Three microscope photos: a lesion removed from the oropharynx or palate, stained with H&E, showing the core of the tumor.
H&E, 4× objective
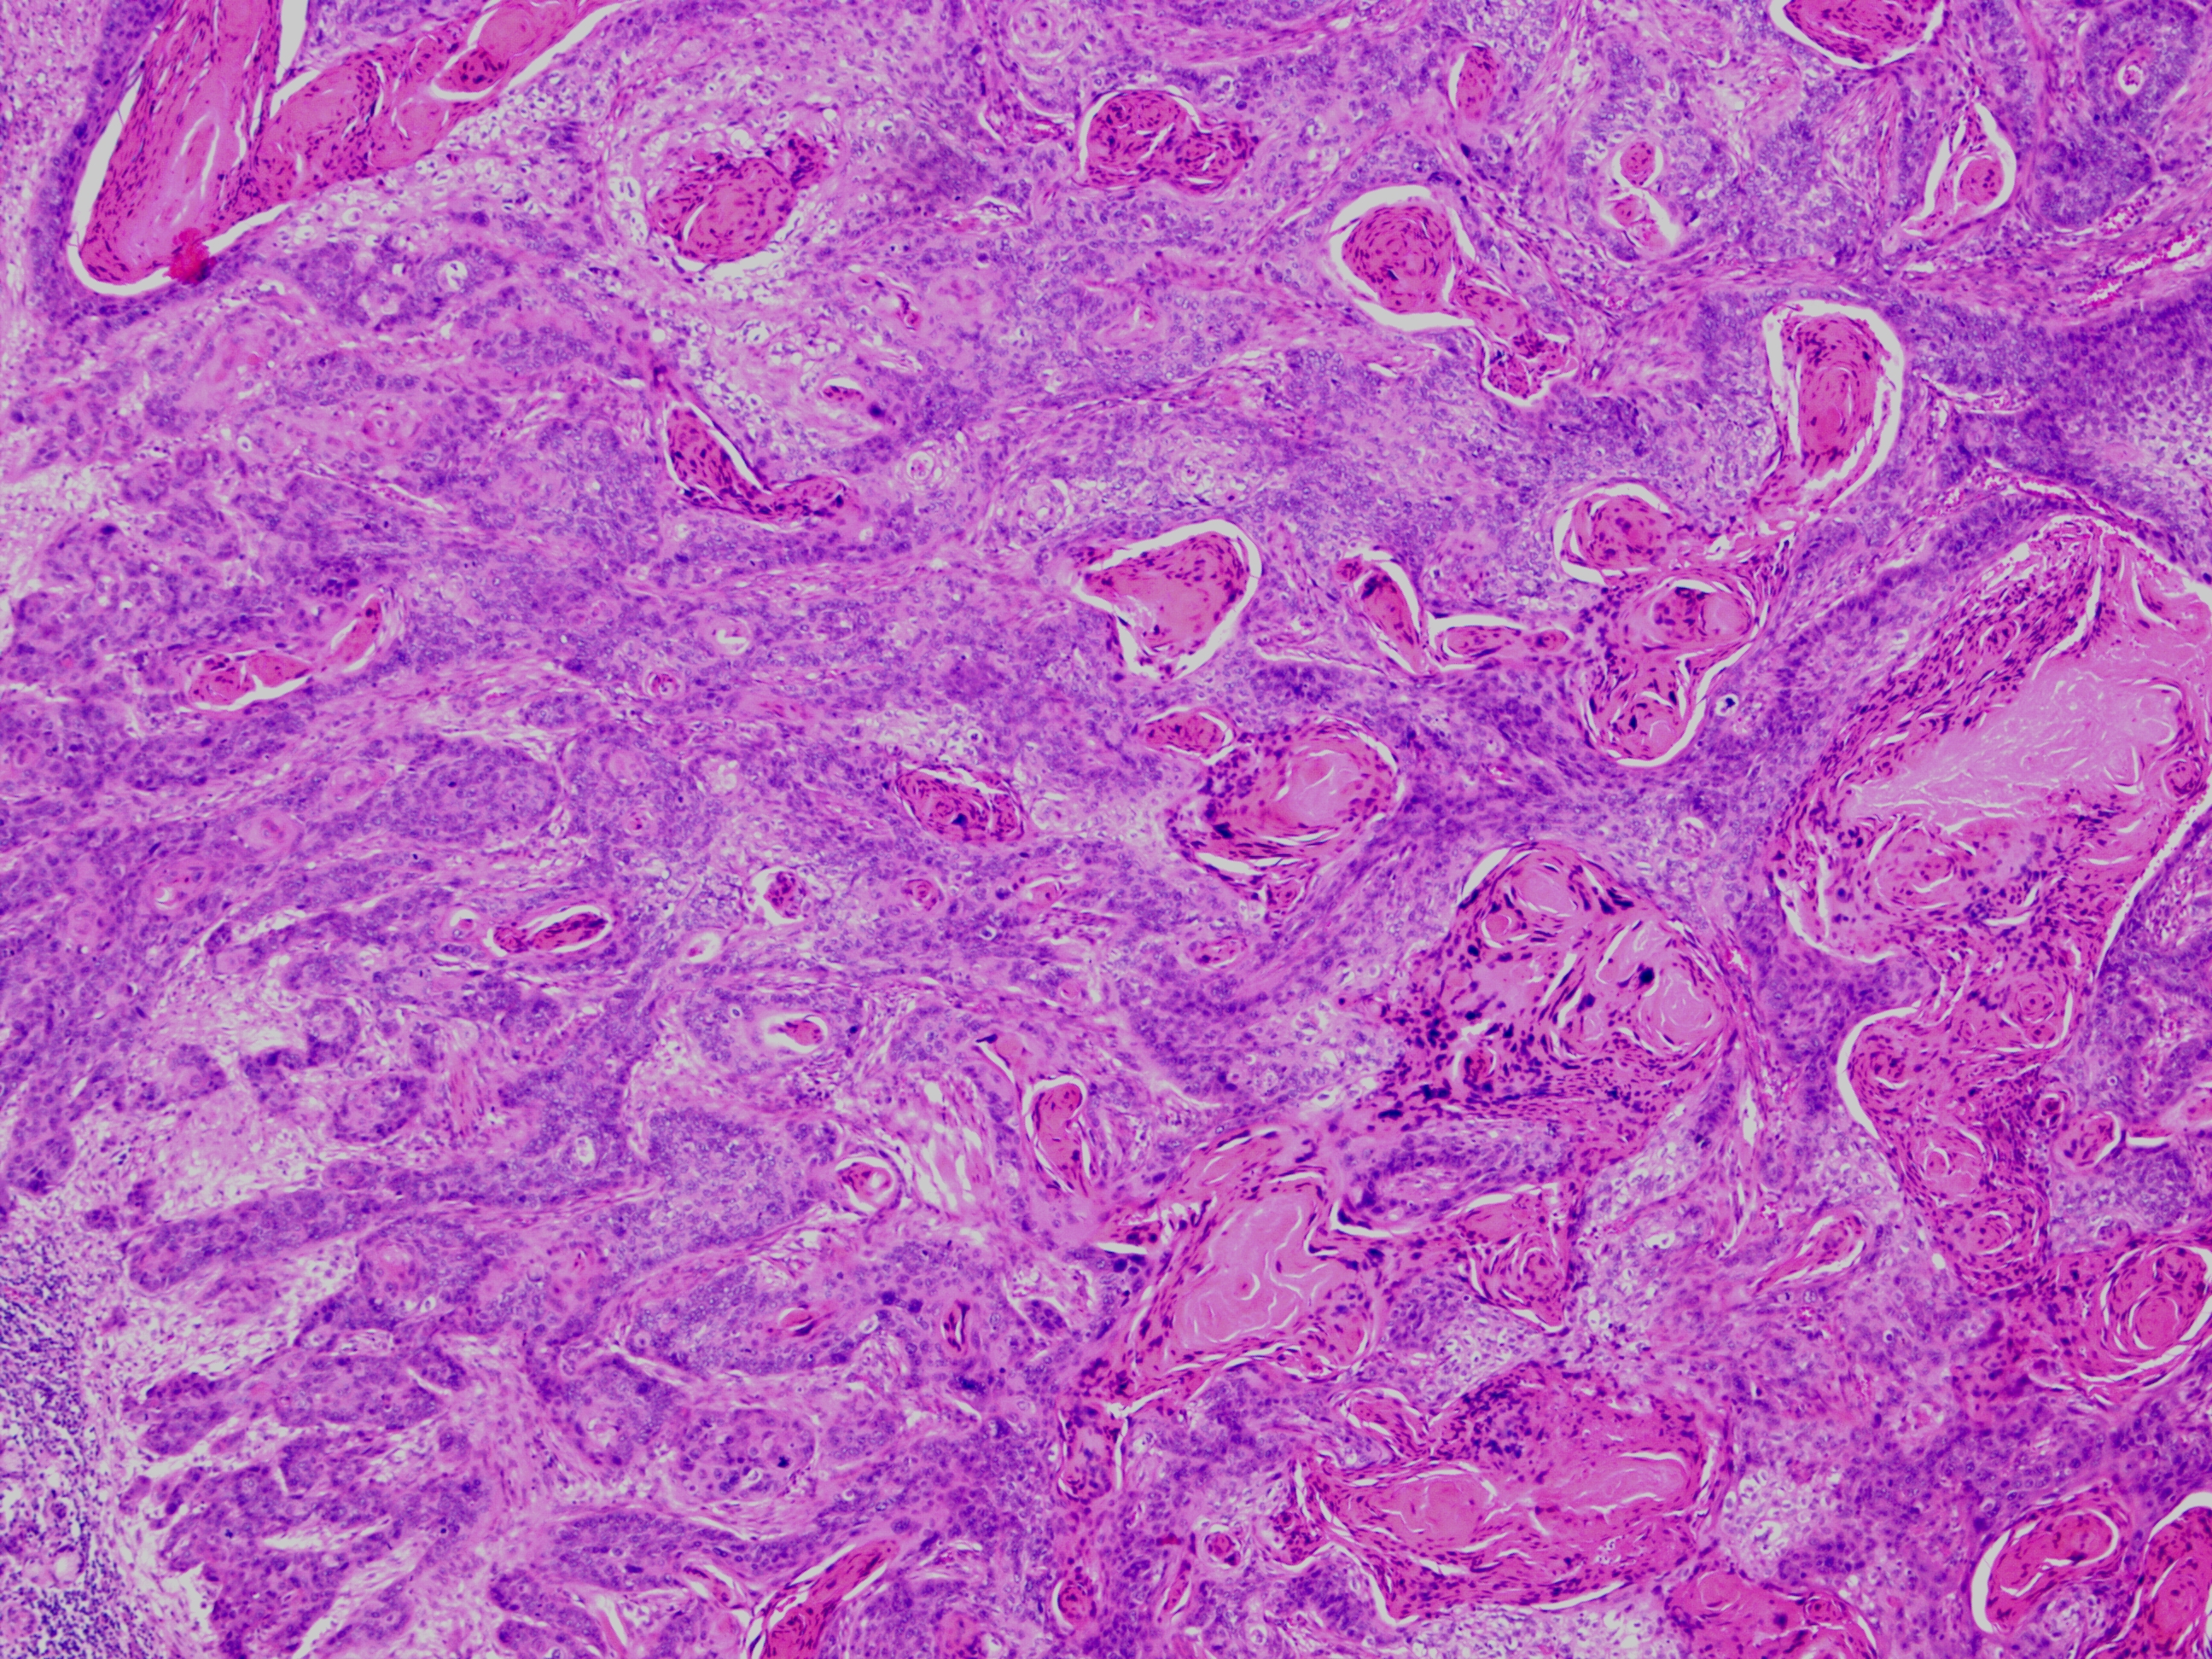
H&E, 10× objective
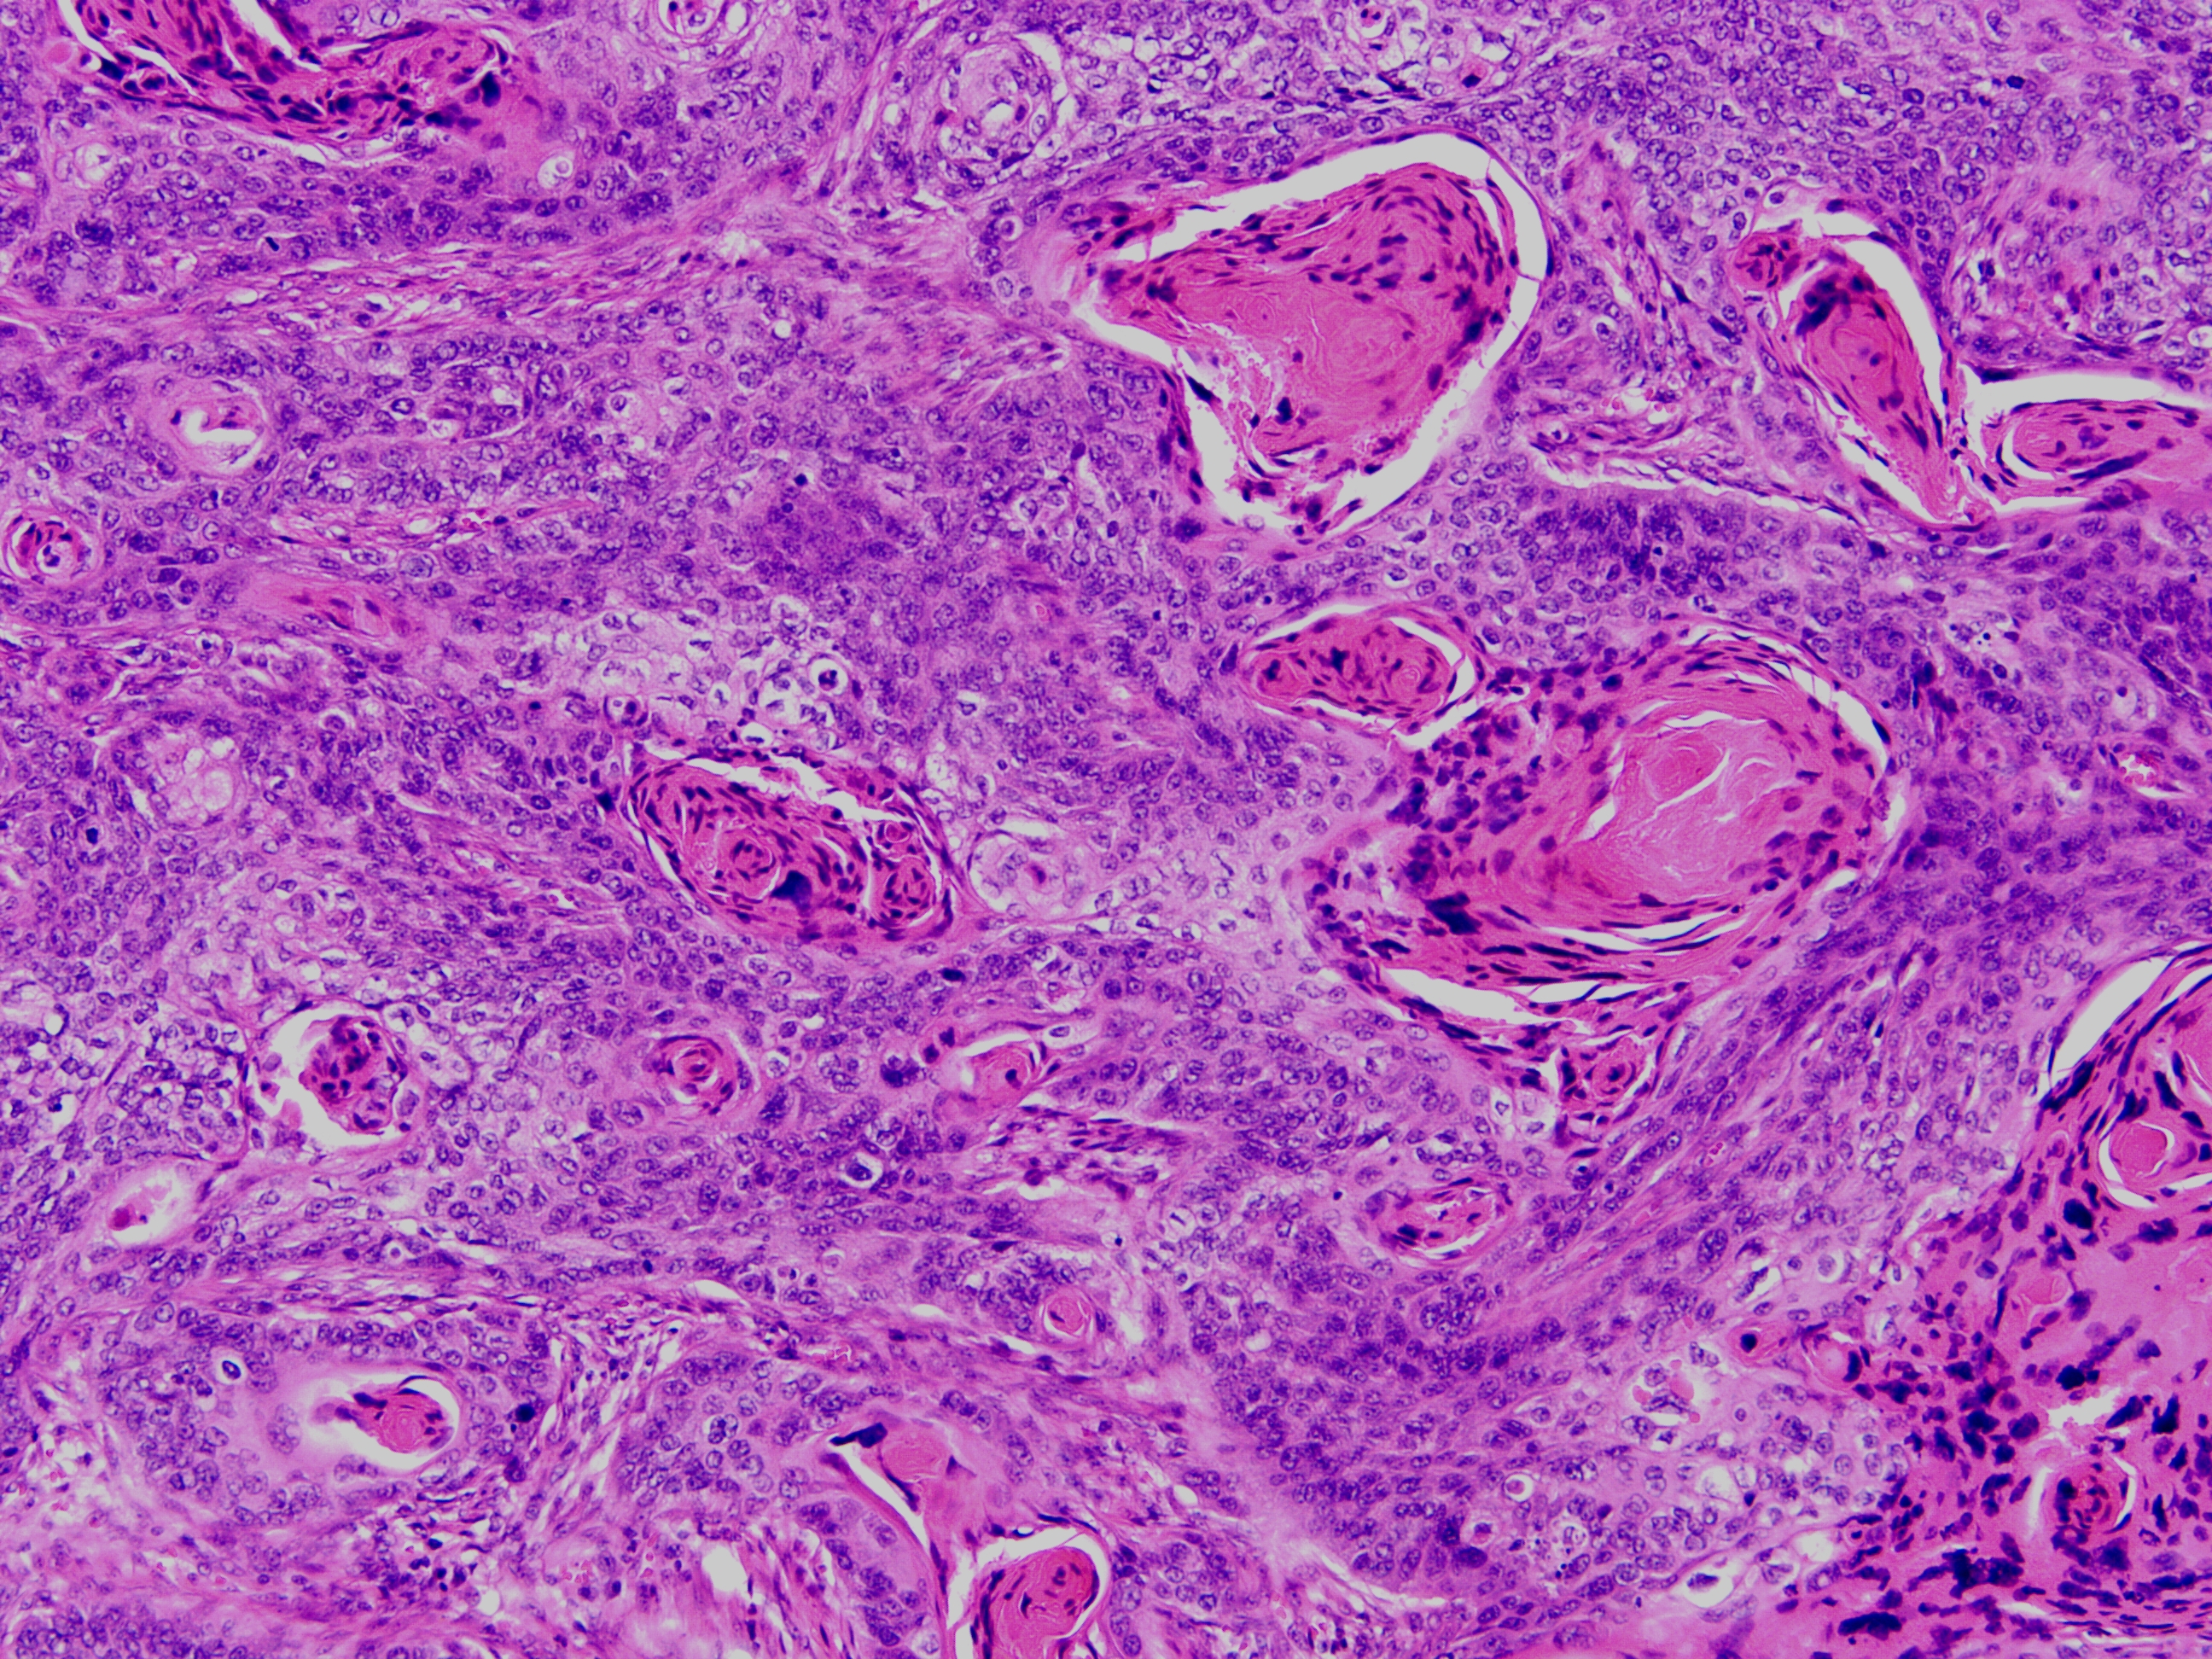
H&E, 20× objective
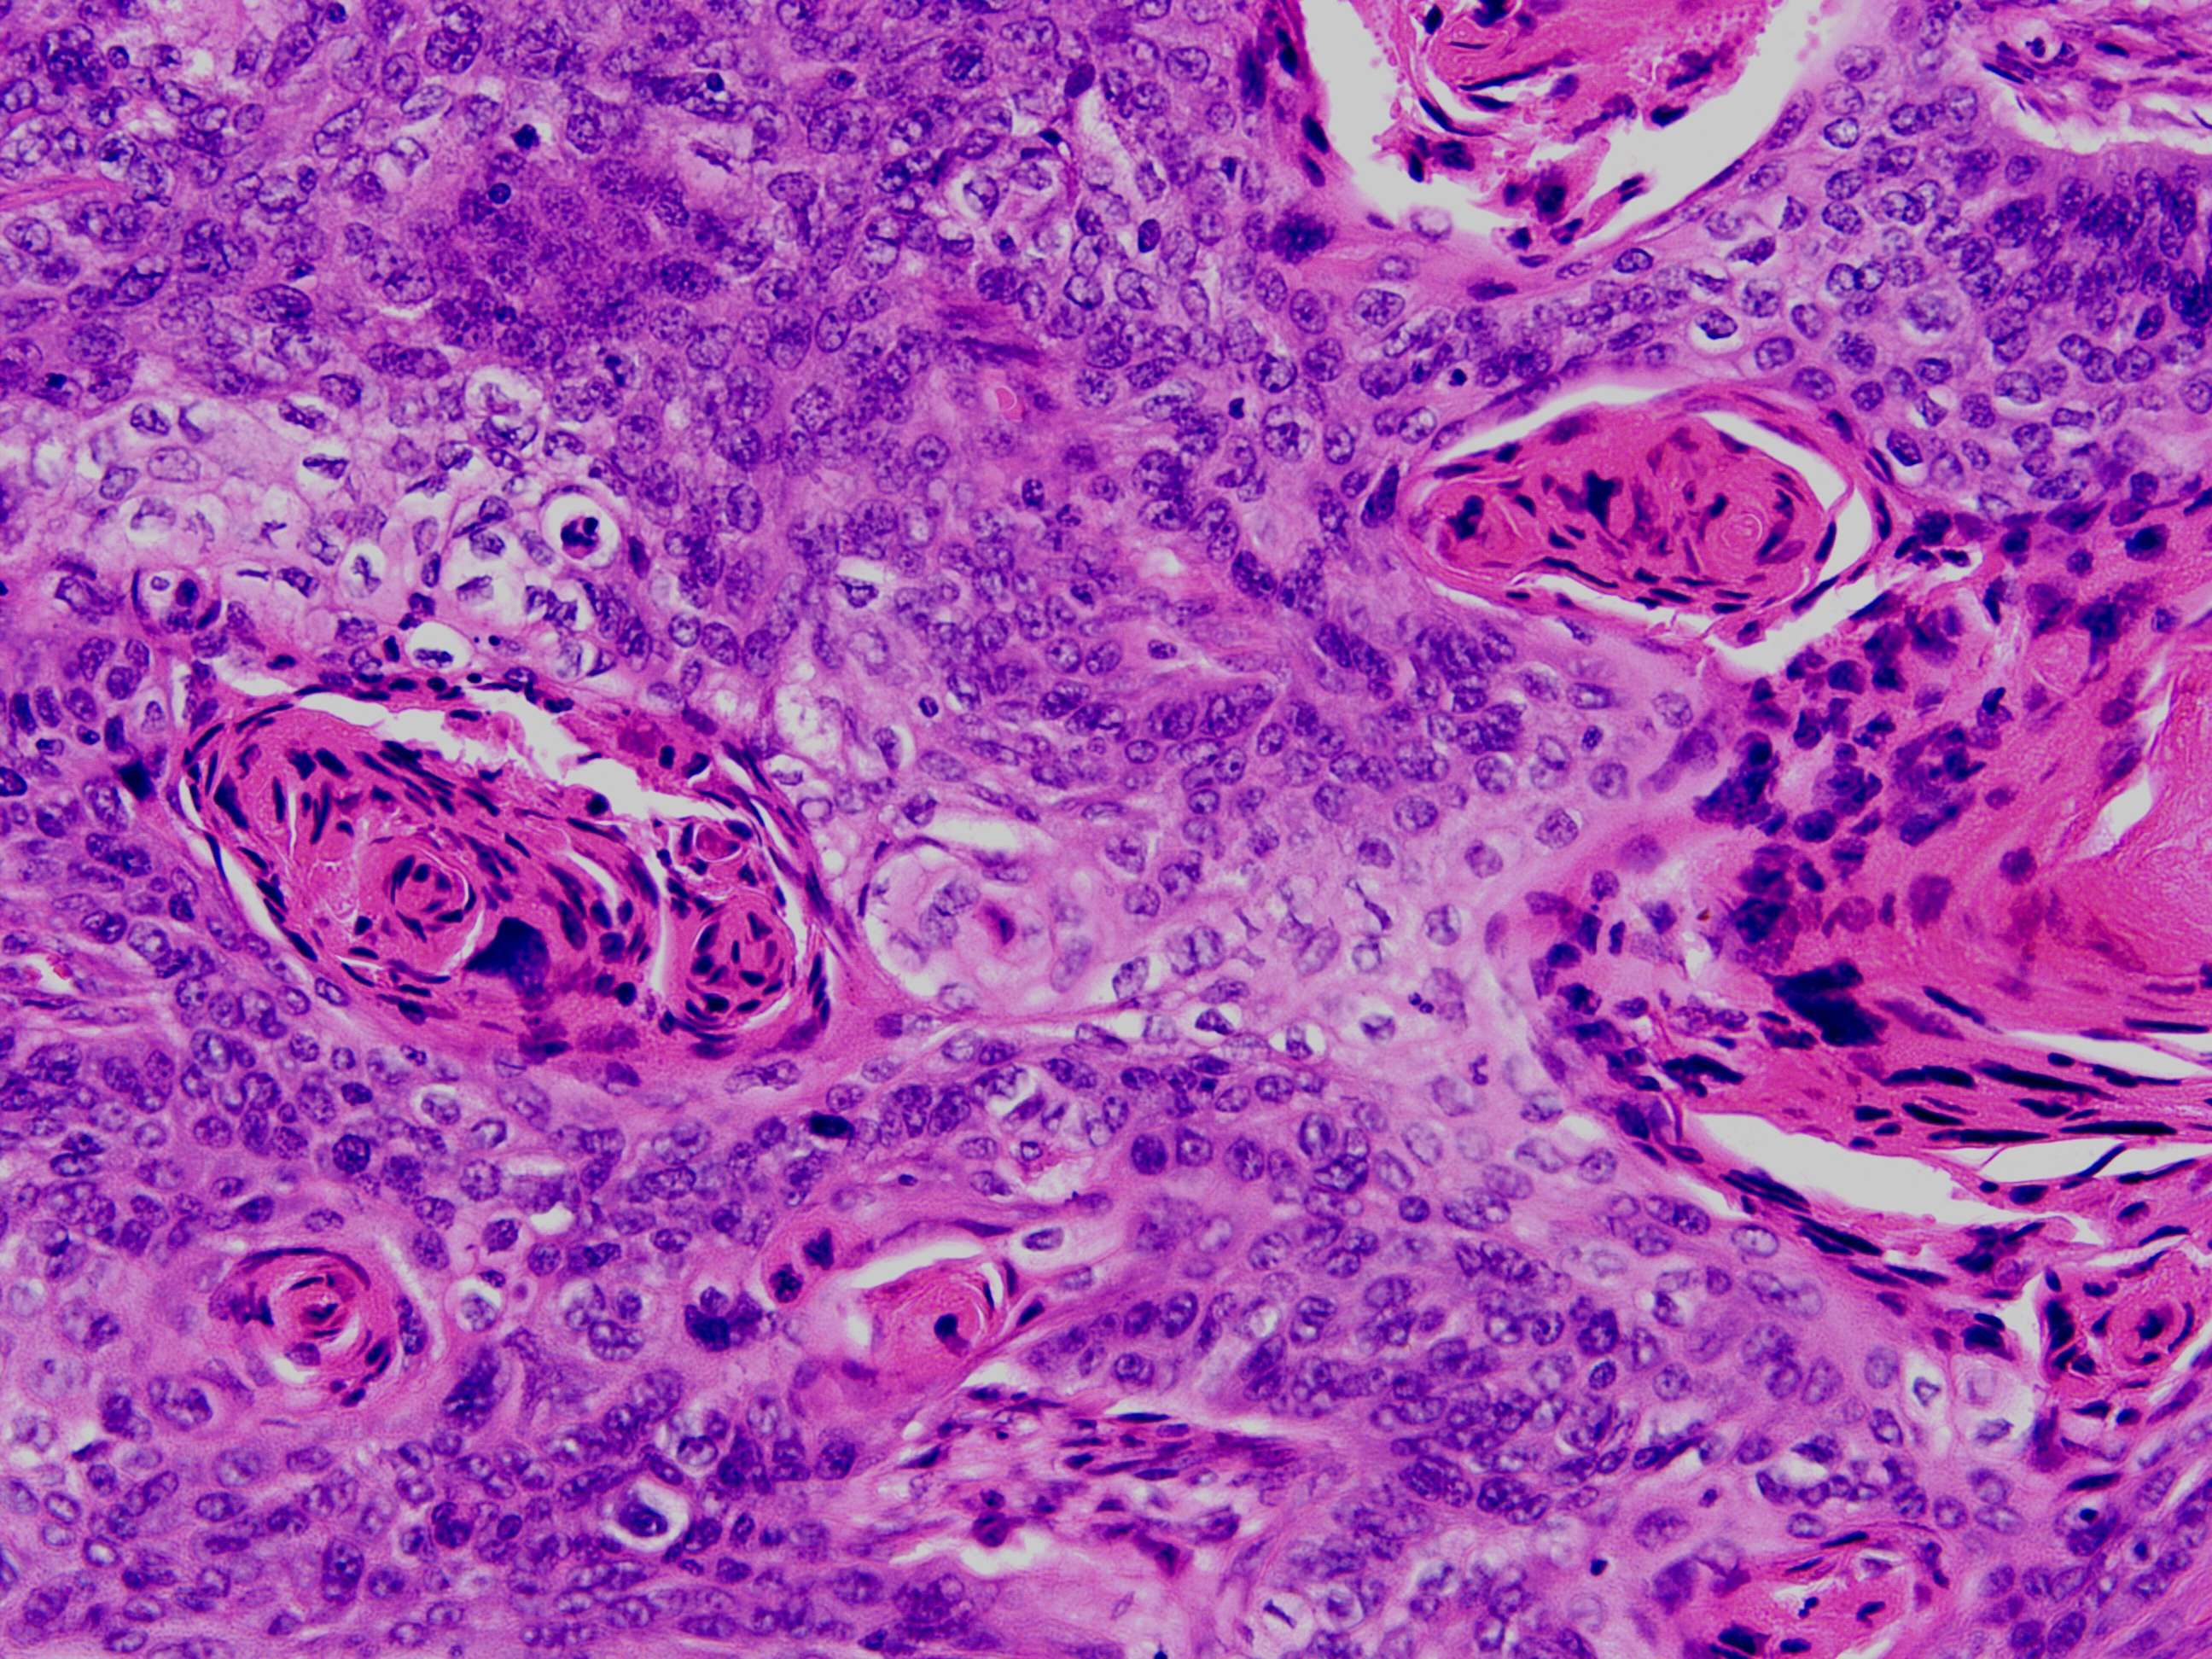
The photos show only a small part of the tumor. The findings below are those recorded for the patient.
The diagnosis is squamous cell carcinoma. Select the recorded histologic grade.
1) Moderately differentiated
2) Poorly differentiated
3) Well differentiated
Answer: 1) Moderately differentiated.
Recorded findings include lymph node metastasis. No evidence of perineural invasion or vascular invasion is recorded. The surgical margin was clear of tumor.